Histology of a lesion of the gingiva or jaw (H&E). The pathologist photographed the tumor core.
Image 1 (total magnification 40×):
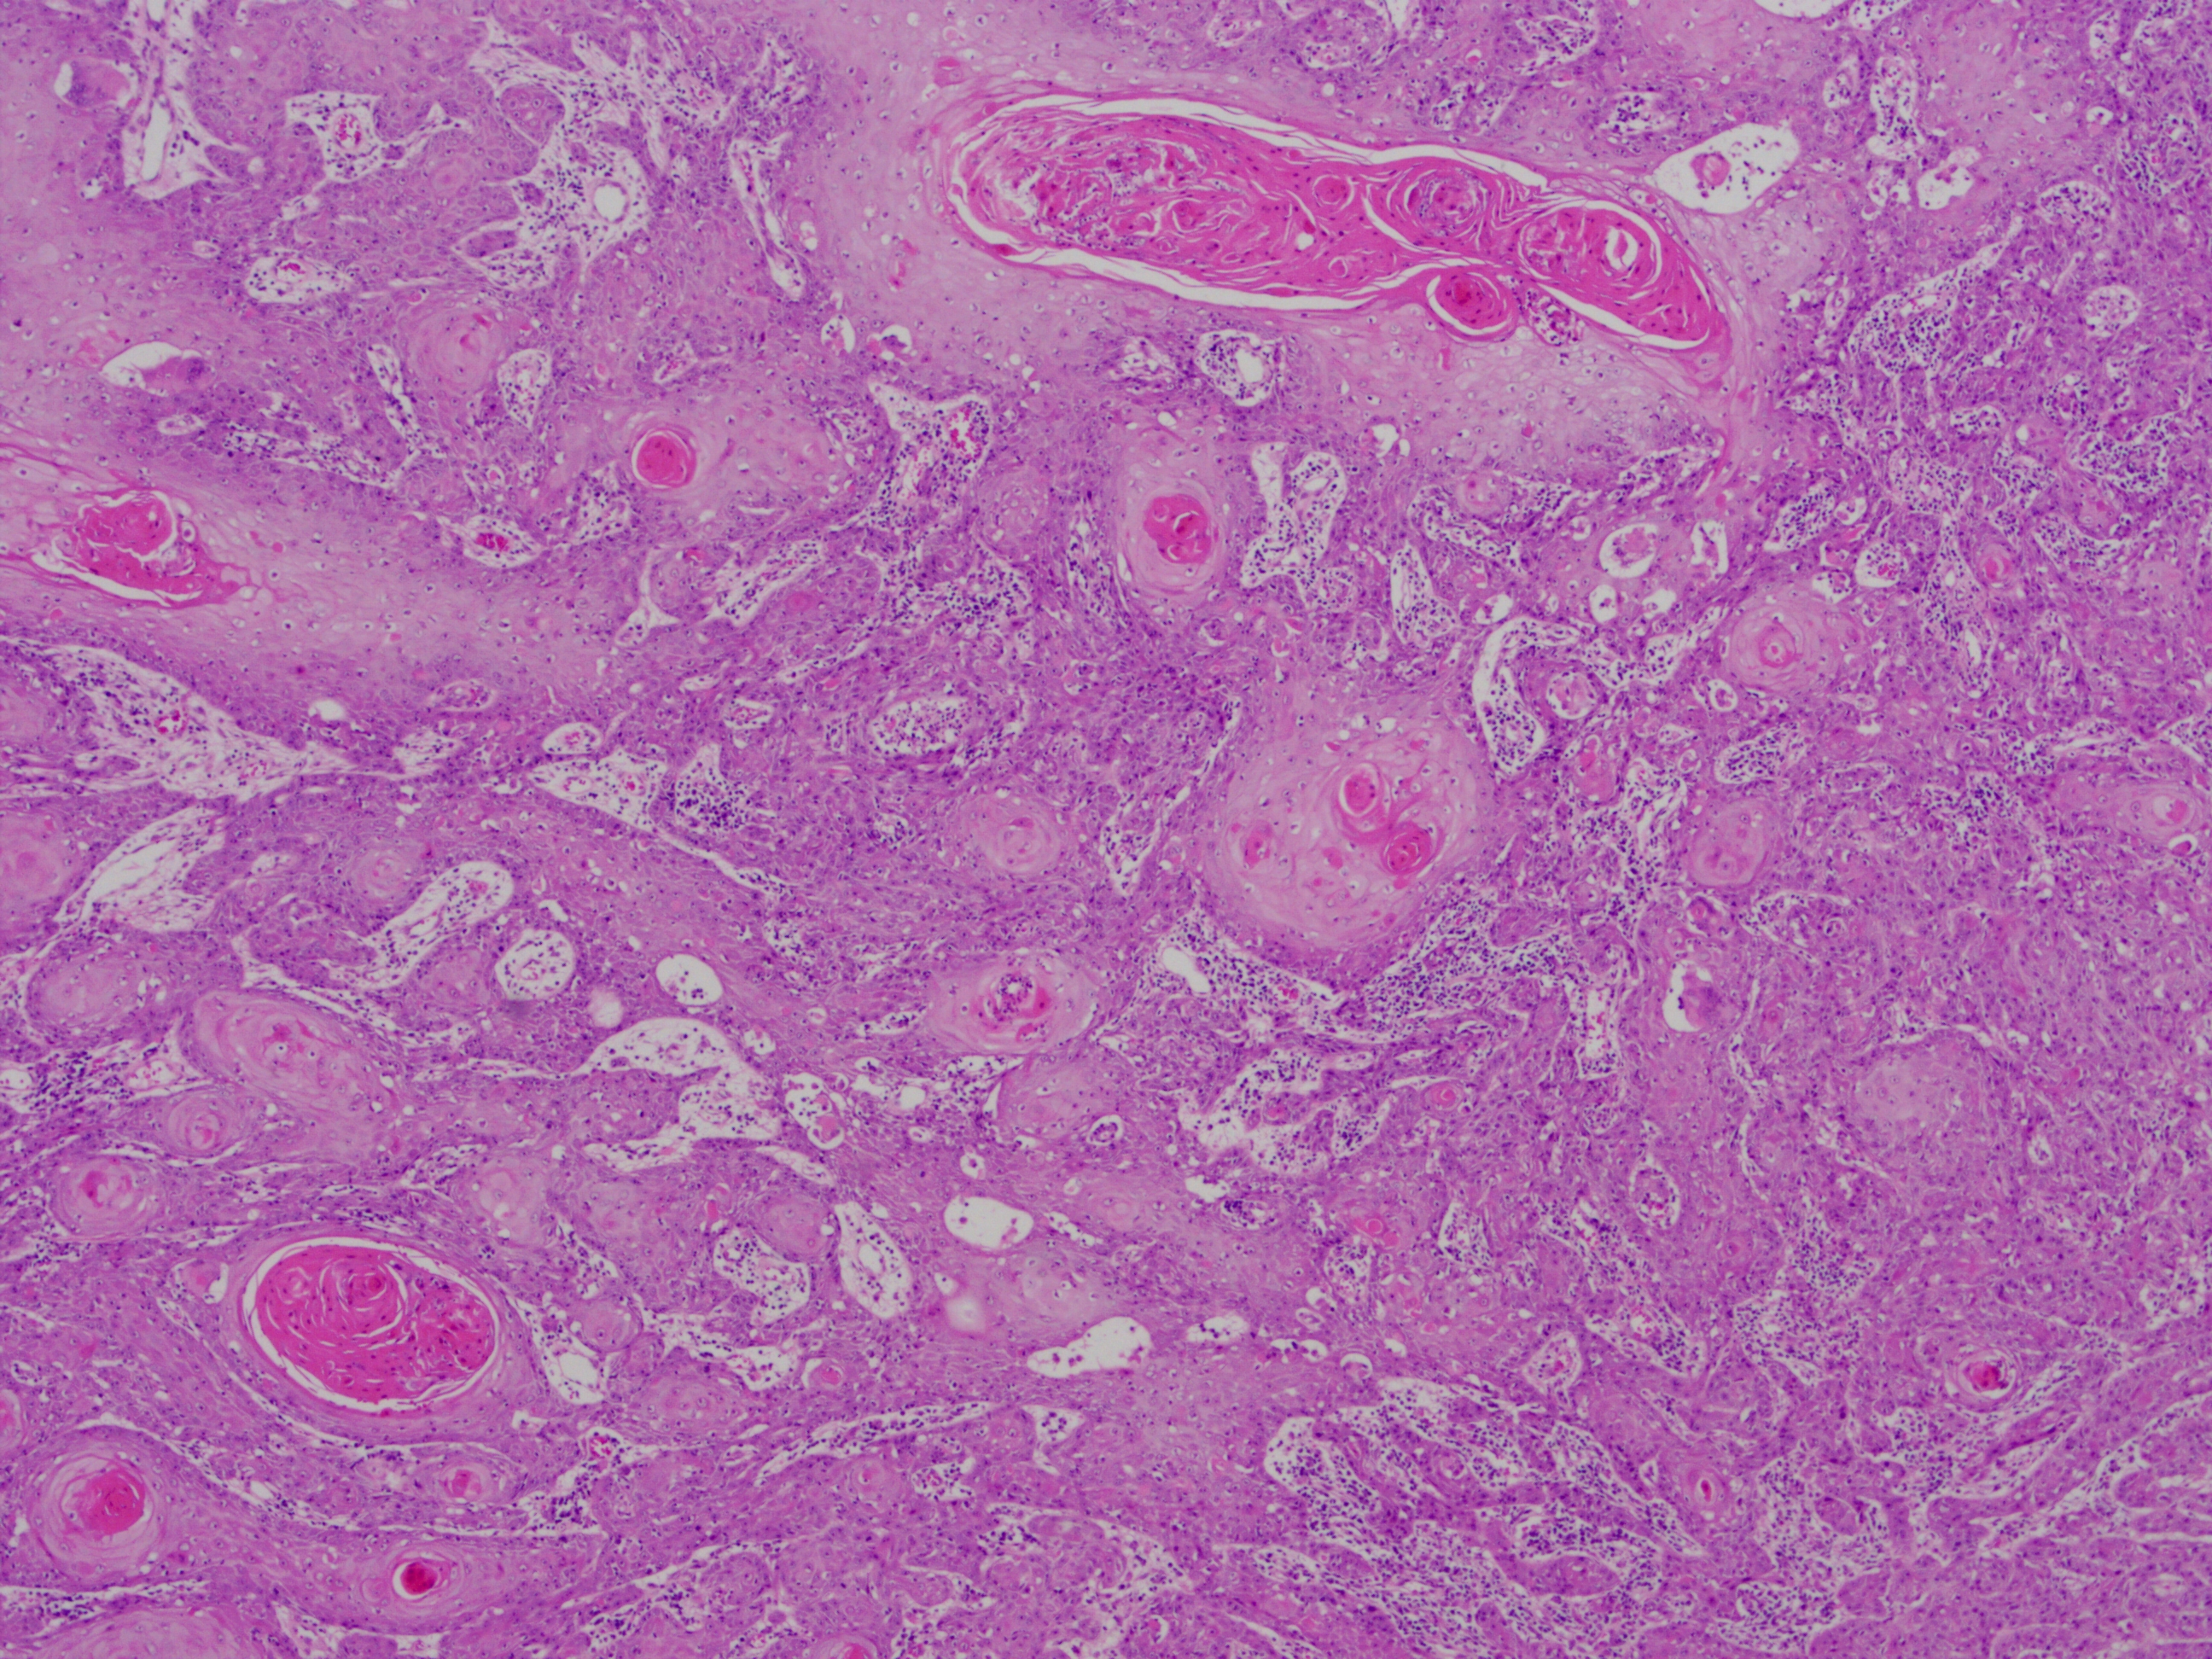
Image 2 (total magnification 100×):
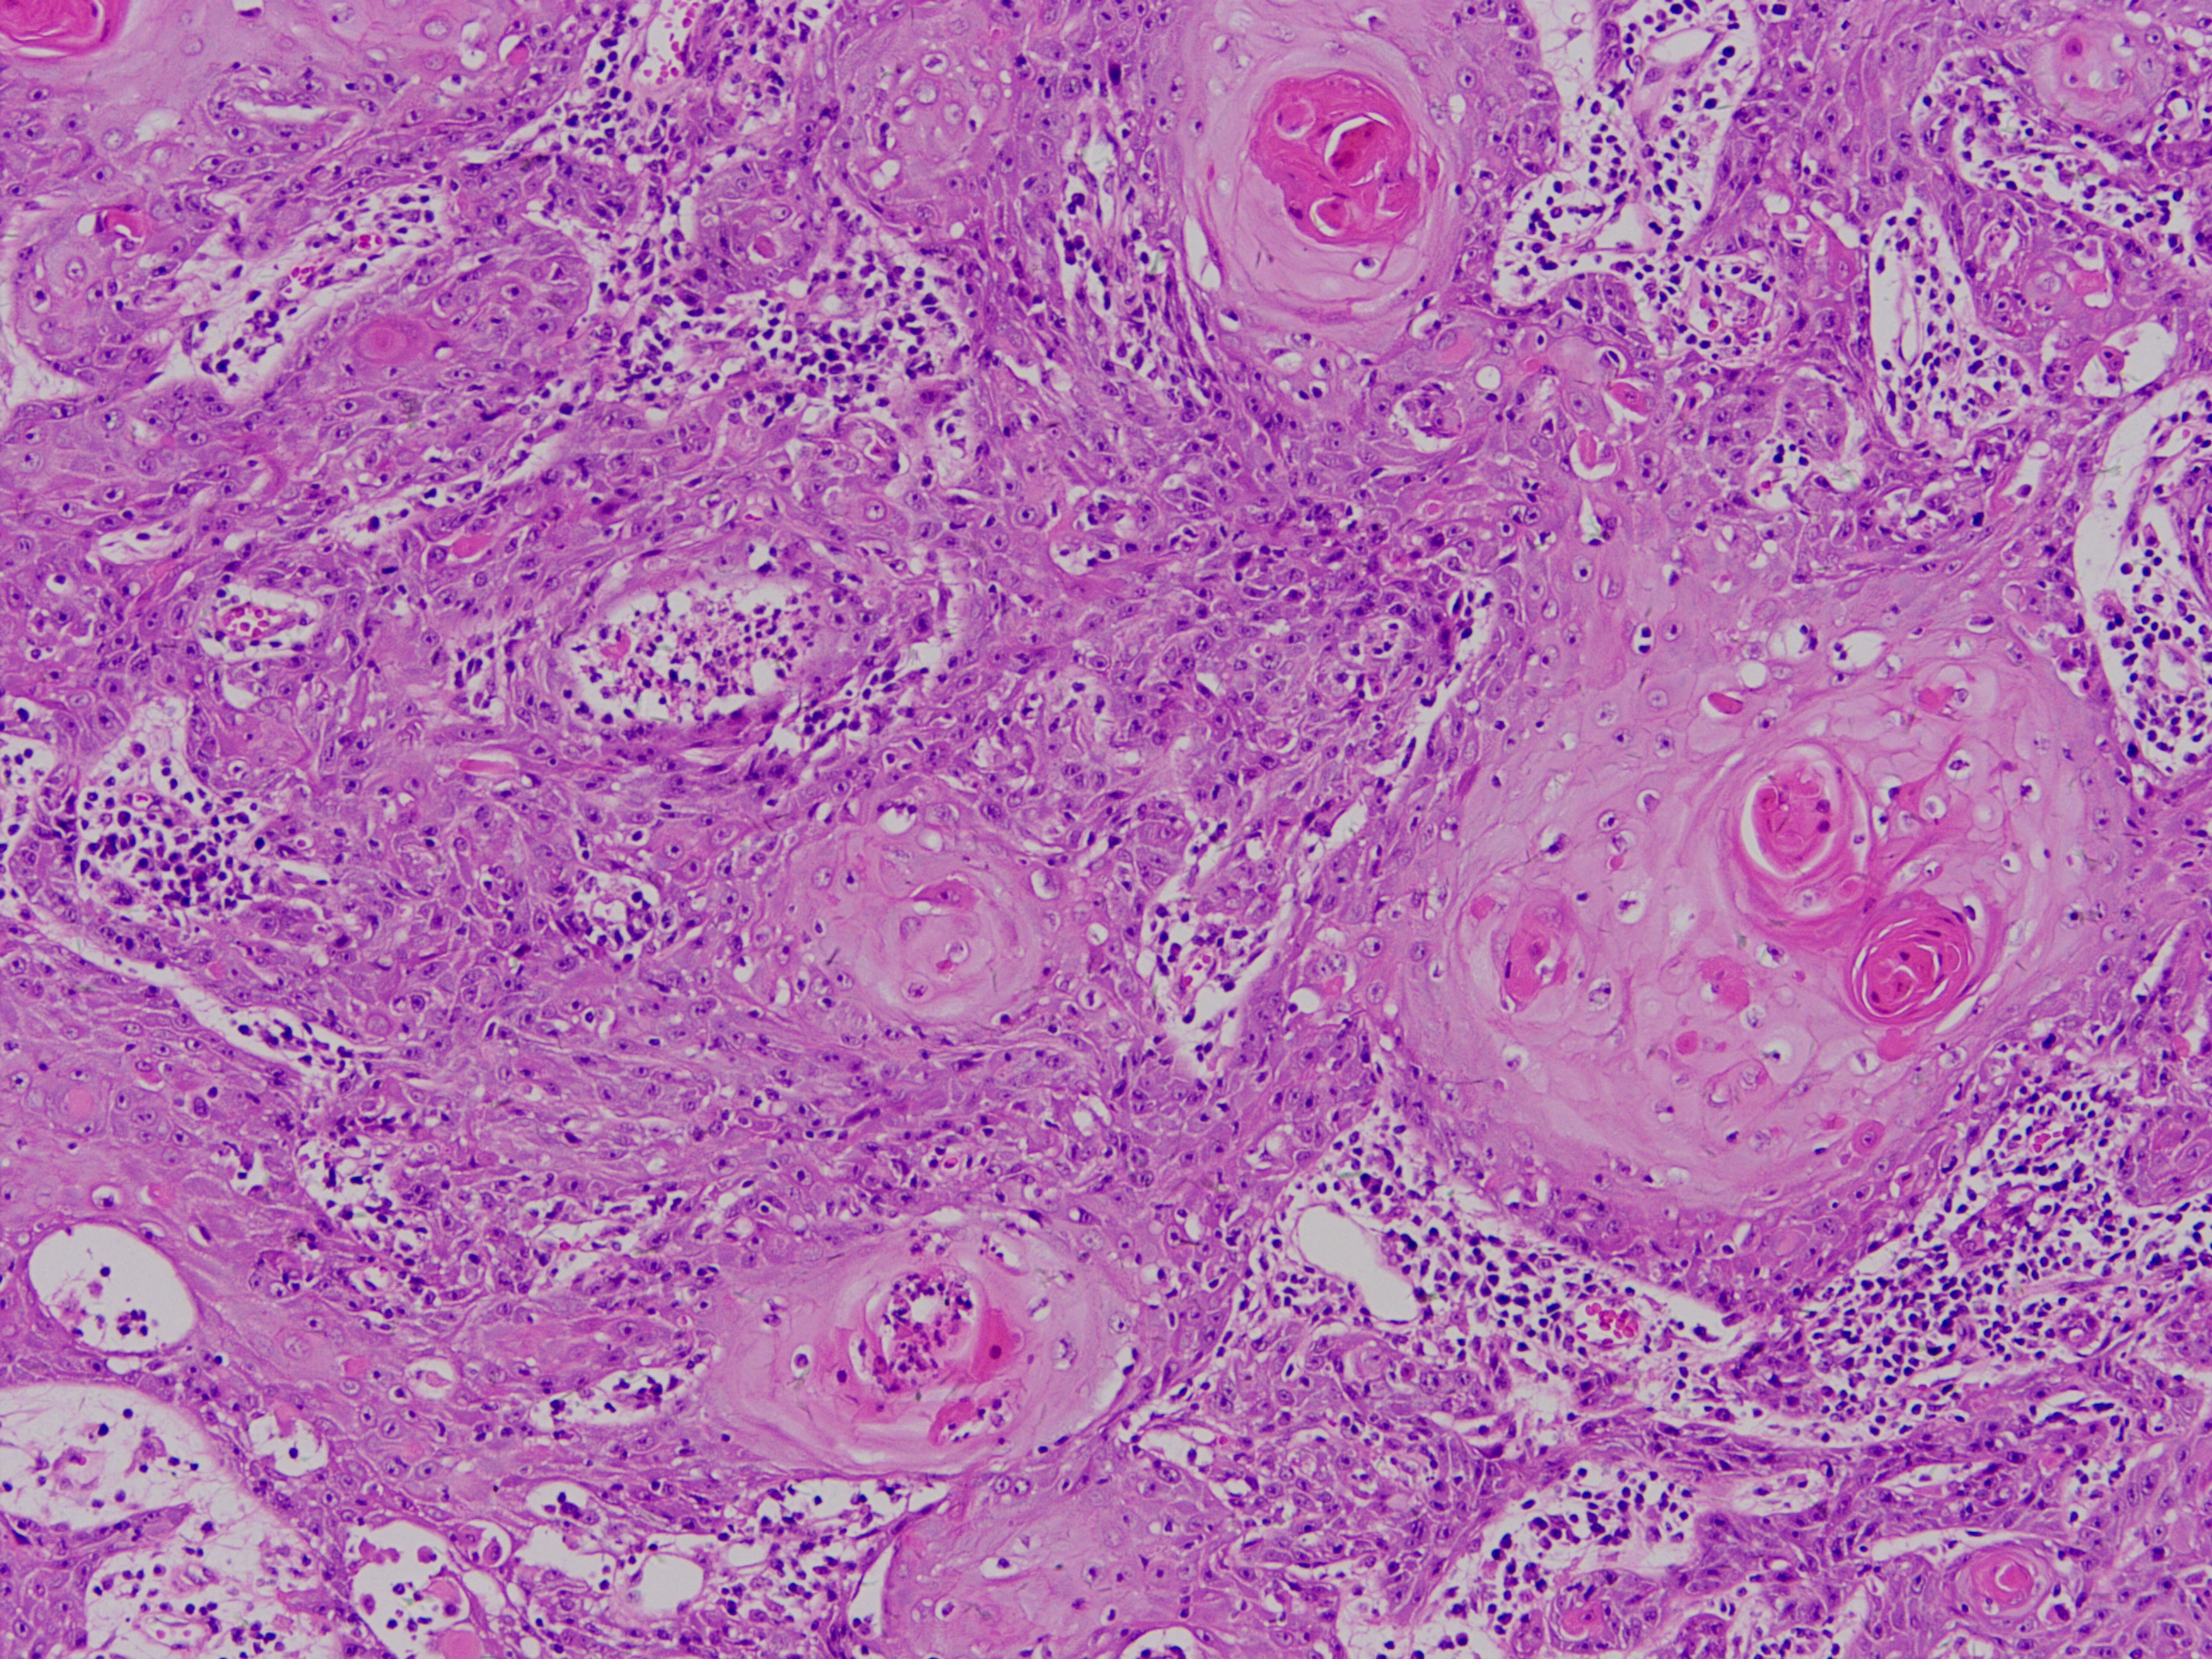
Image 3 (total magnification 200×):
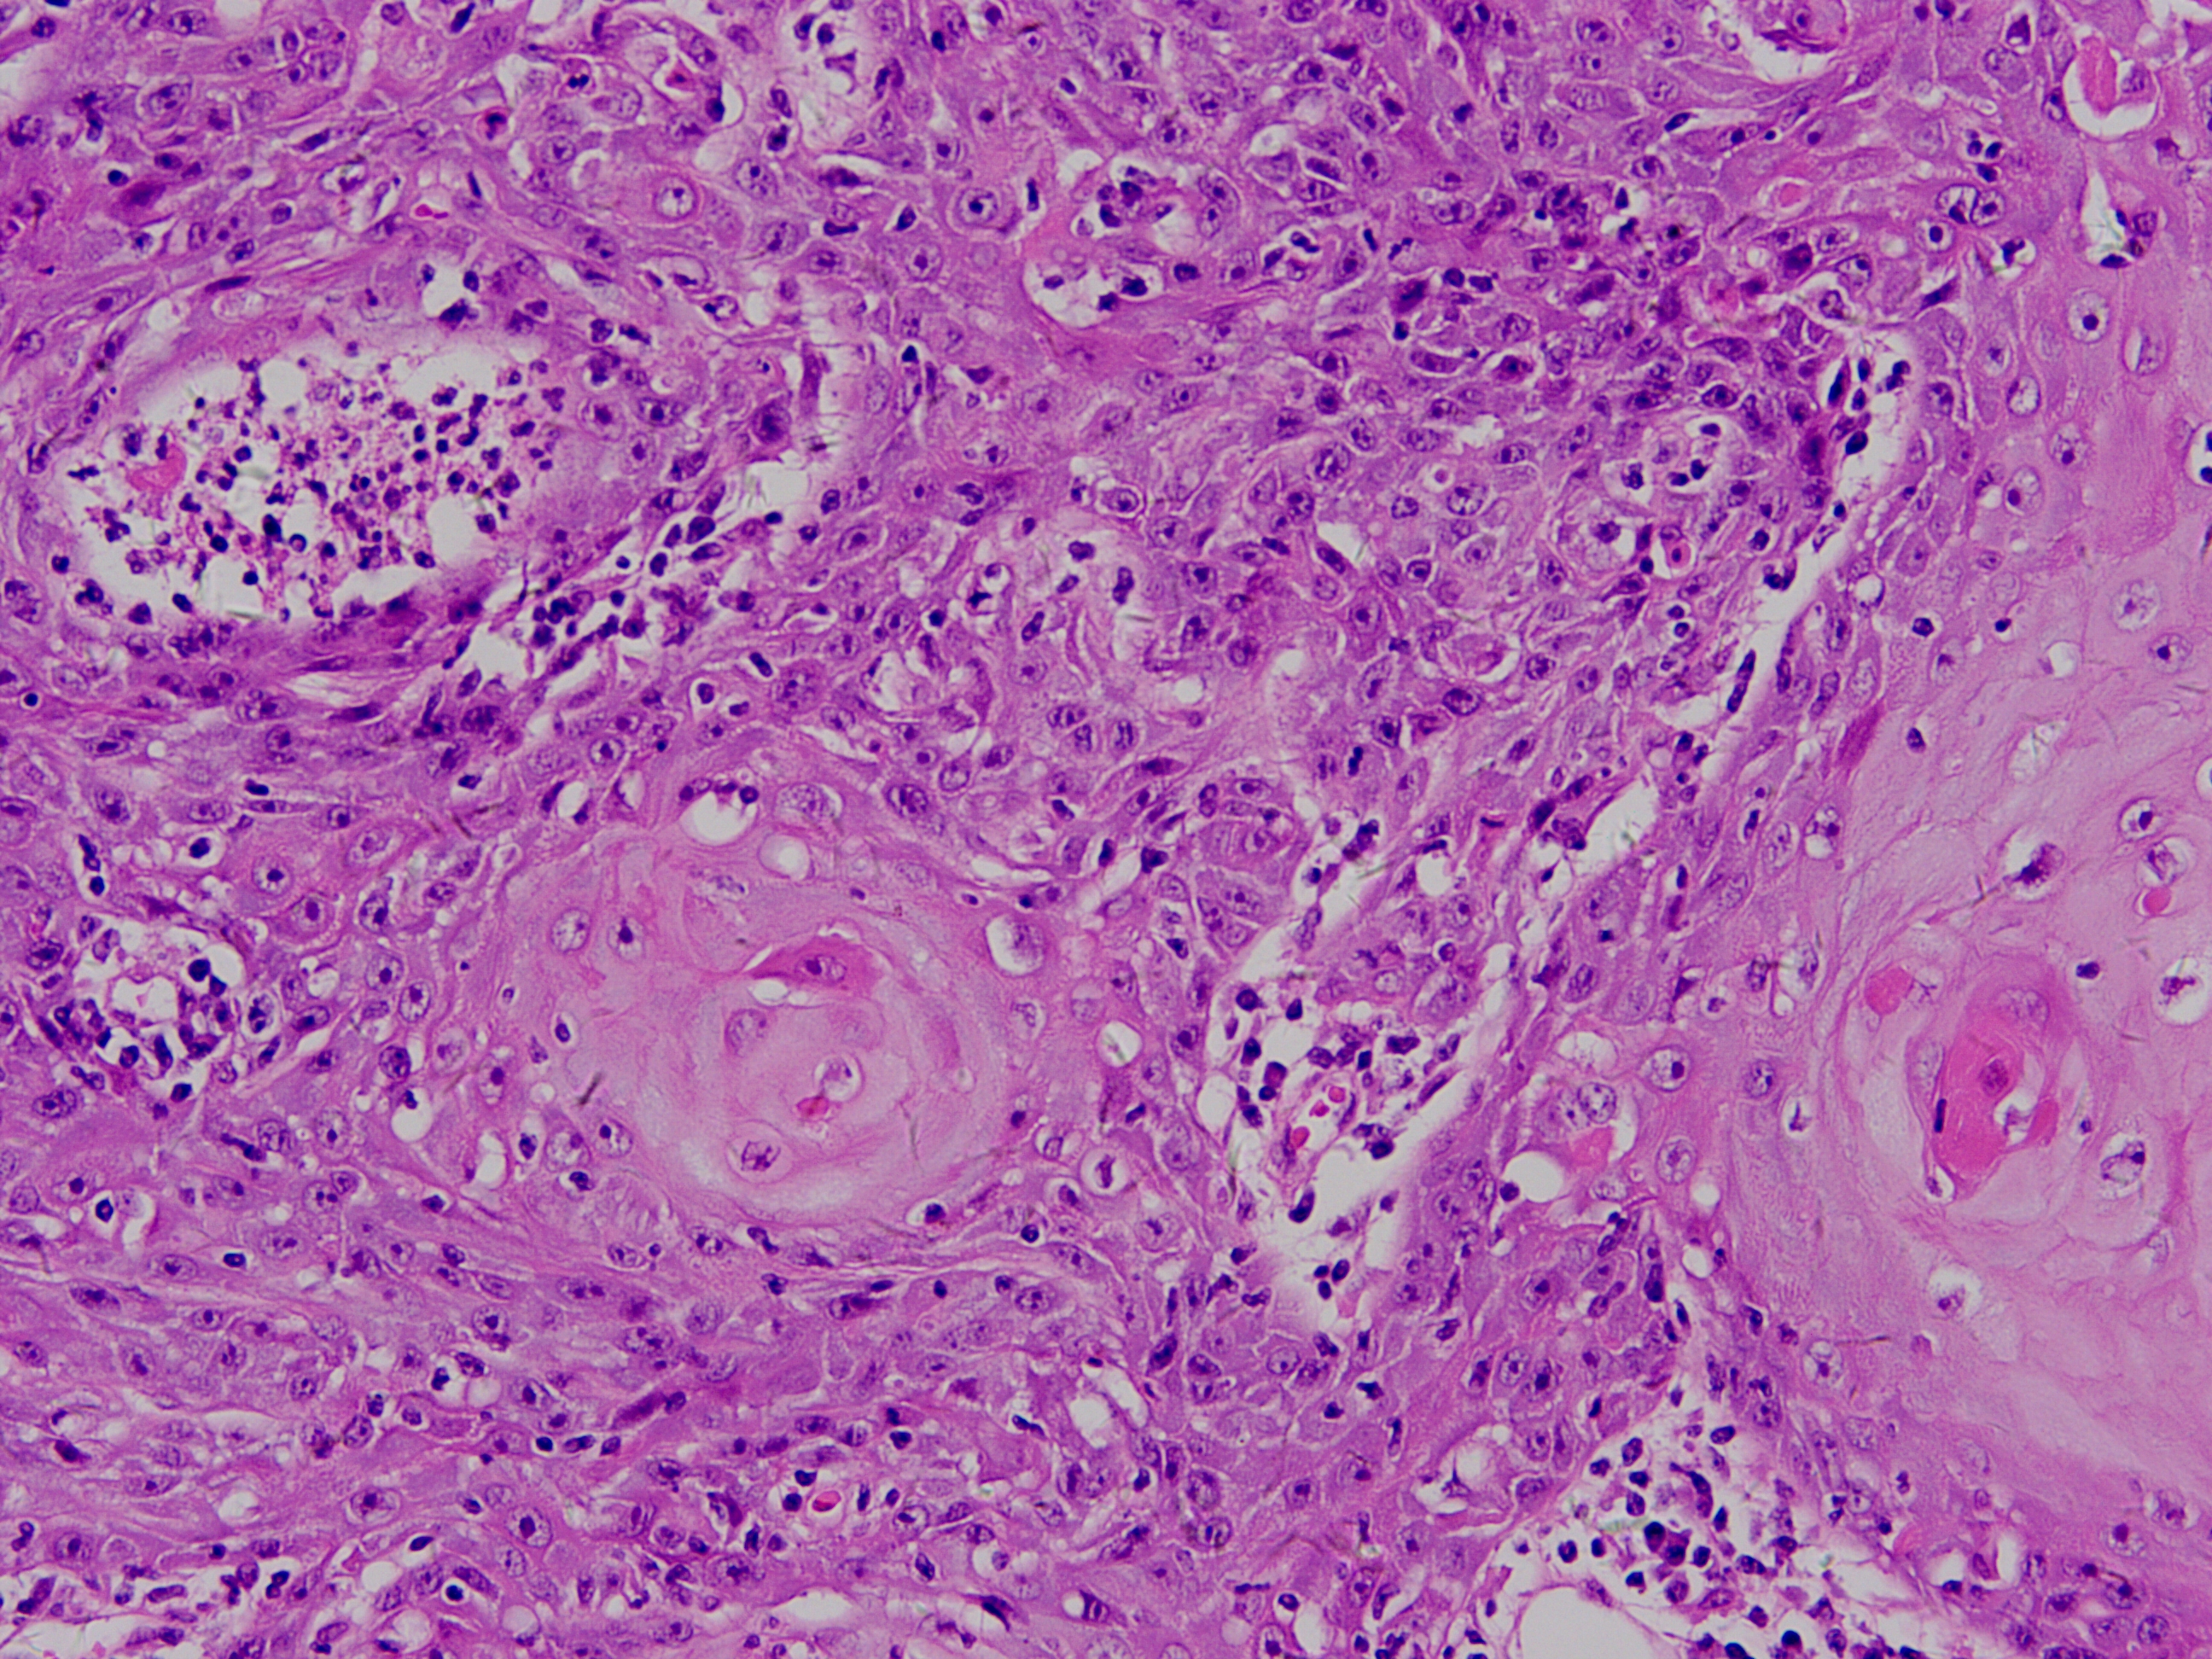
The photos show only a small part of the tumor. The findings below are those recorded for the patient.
Diagnosis: oral squamous cell carcinoma
Tumor differentiation: moderately differentiated
Perineural invasion: not recorded
Vascular invasion: not recorded
Regional lymph node metastasis: not recorded
Resection margin: clear of tumor